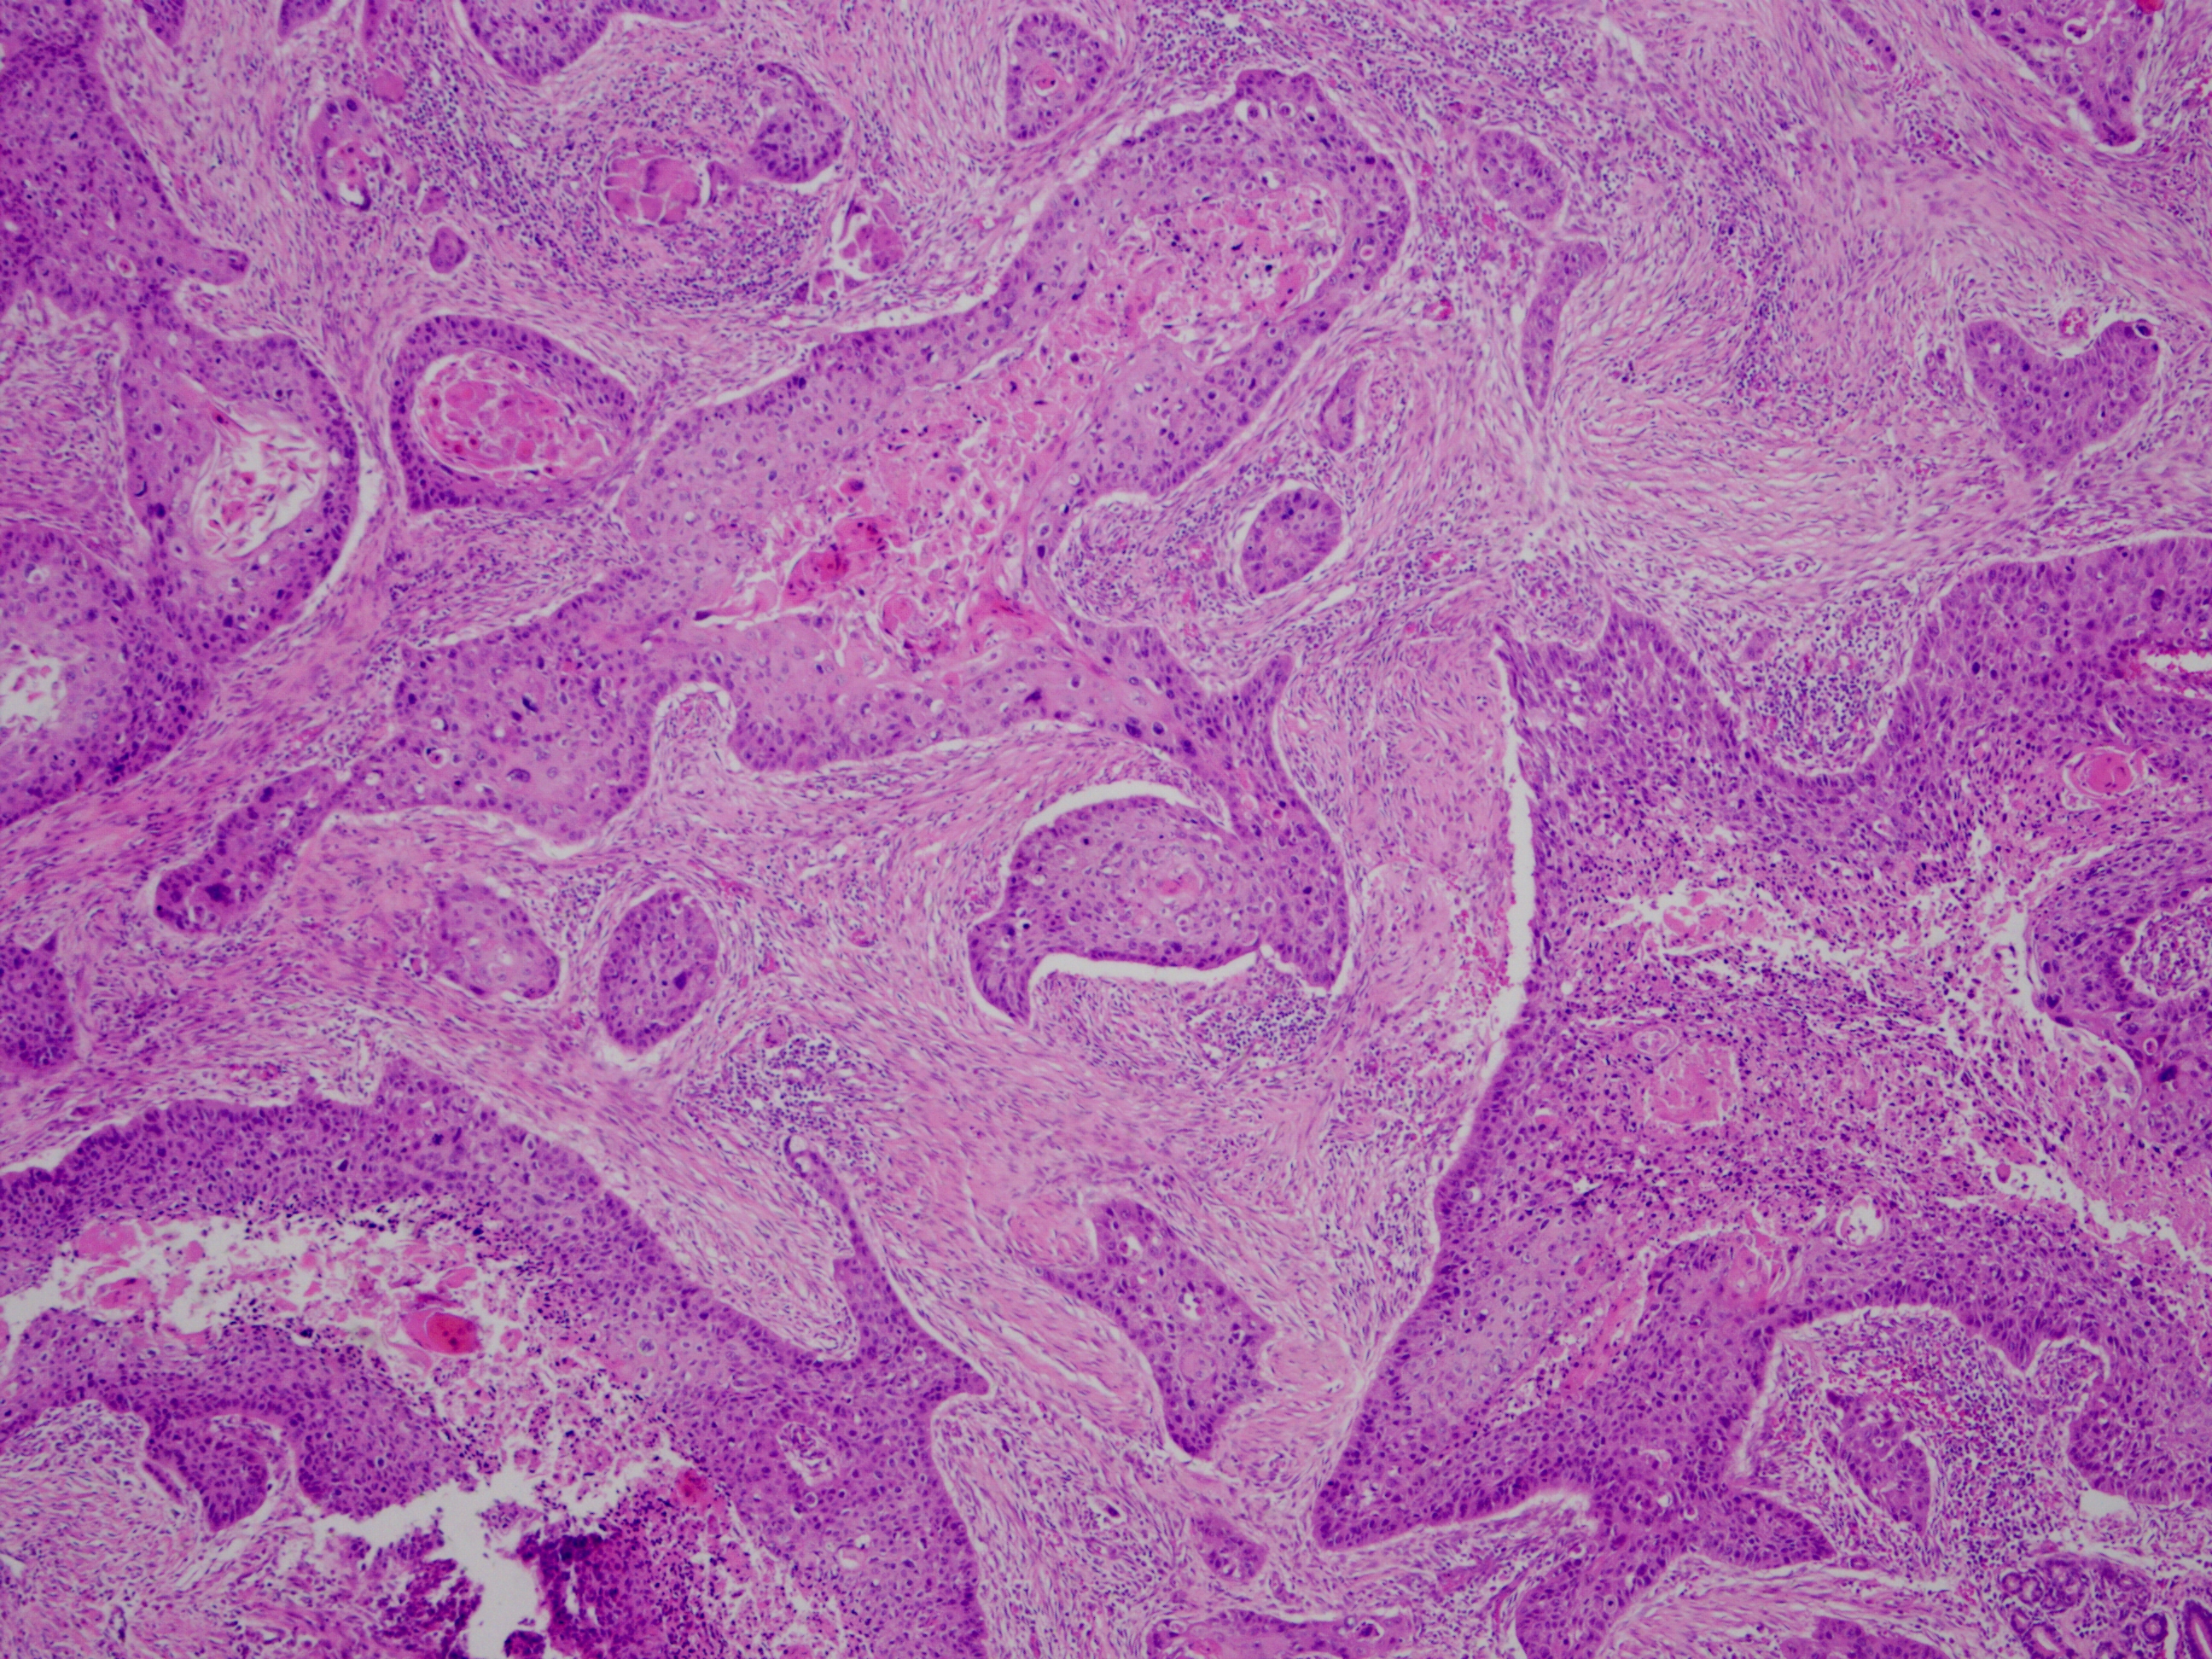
View 1: total magnification 40×.
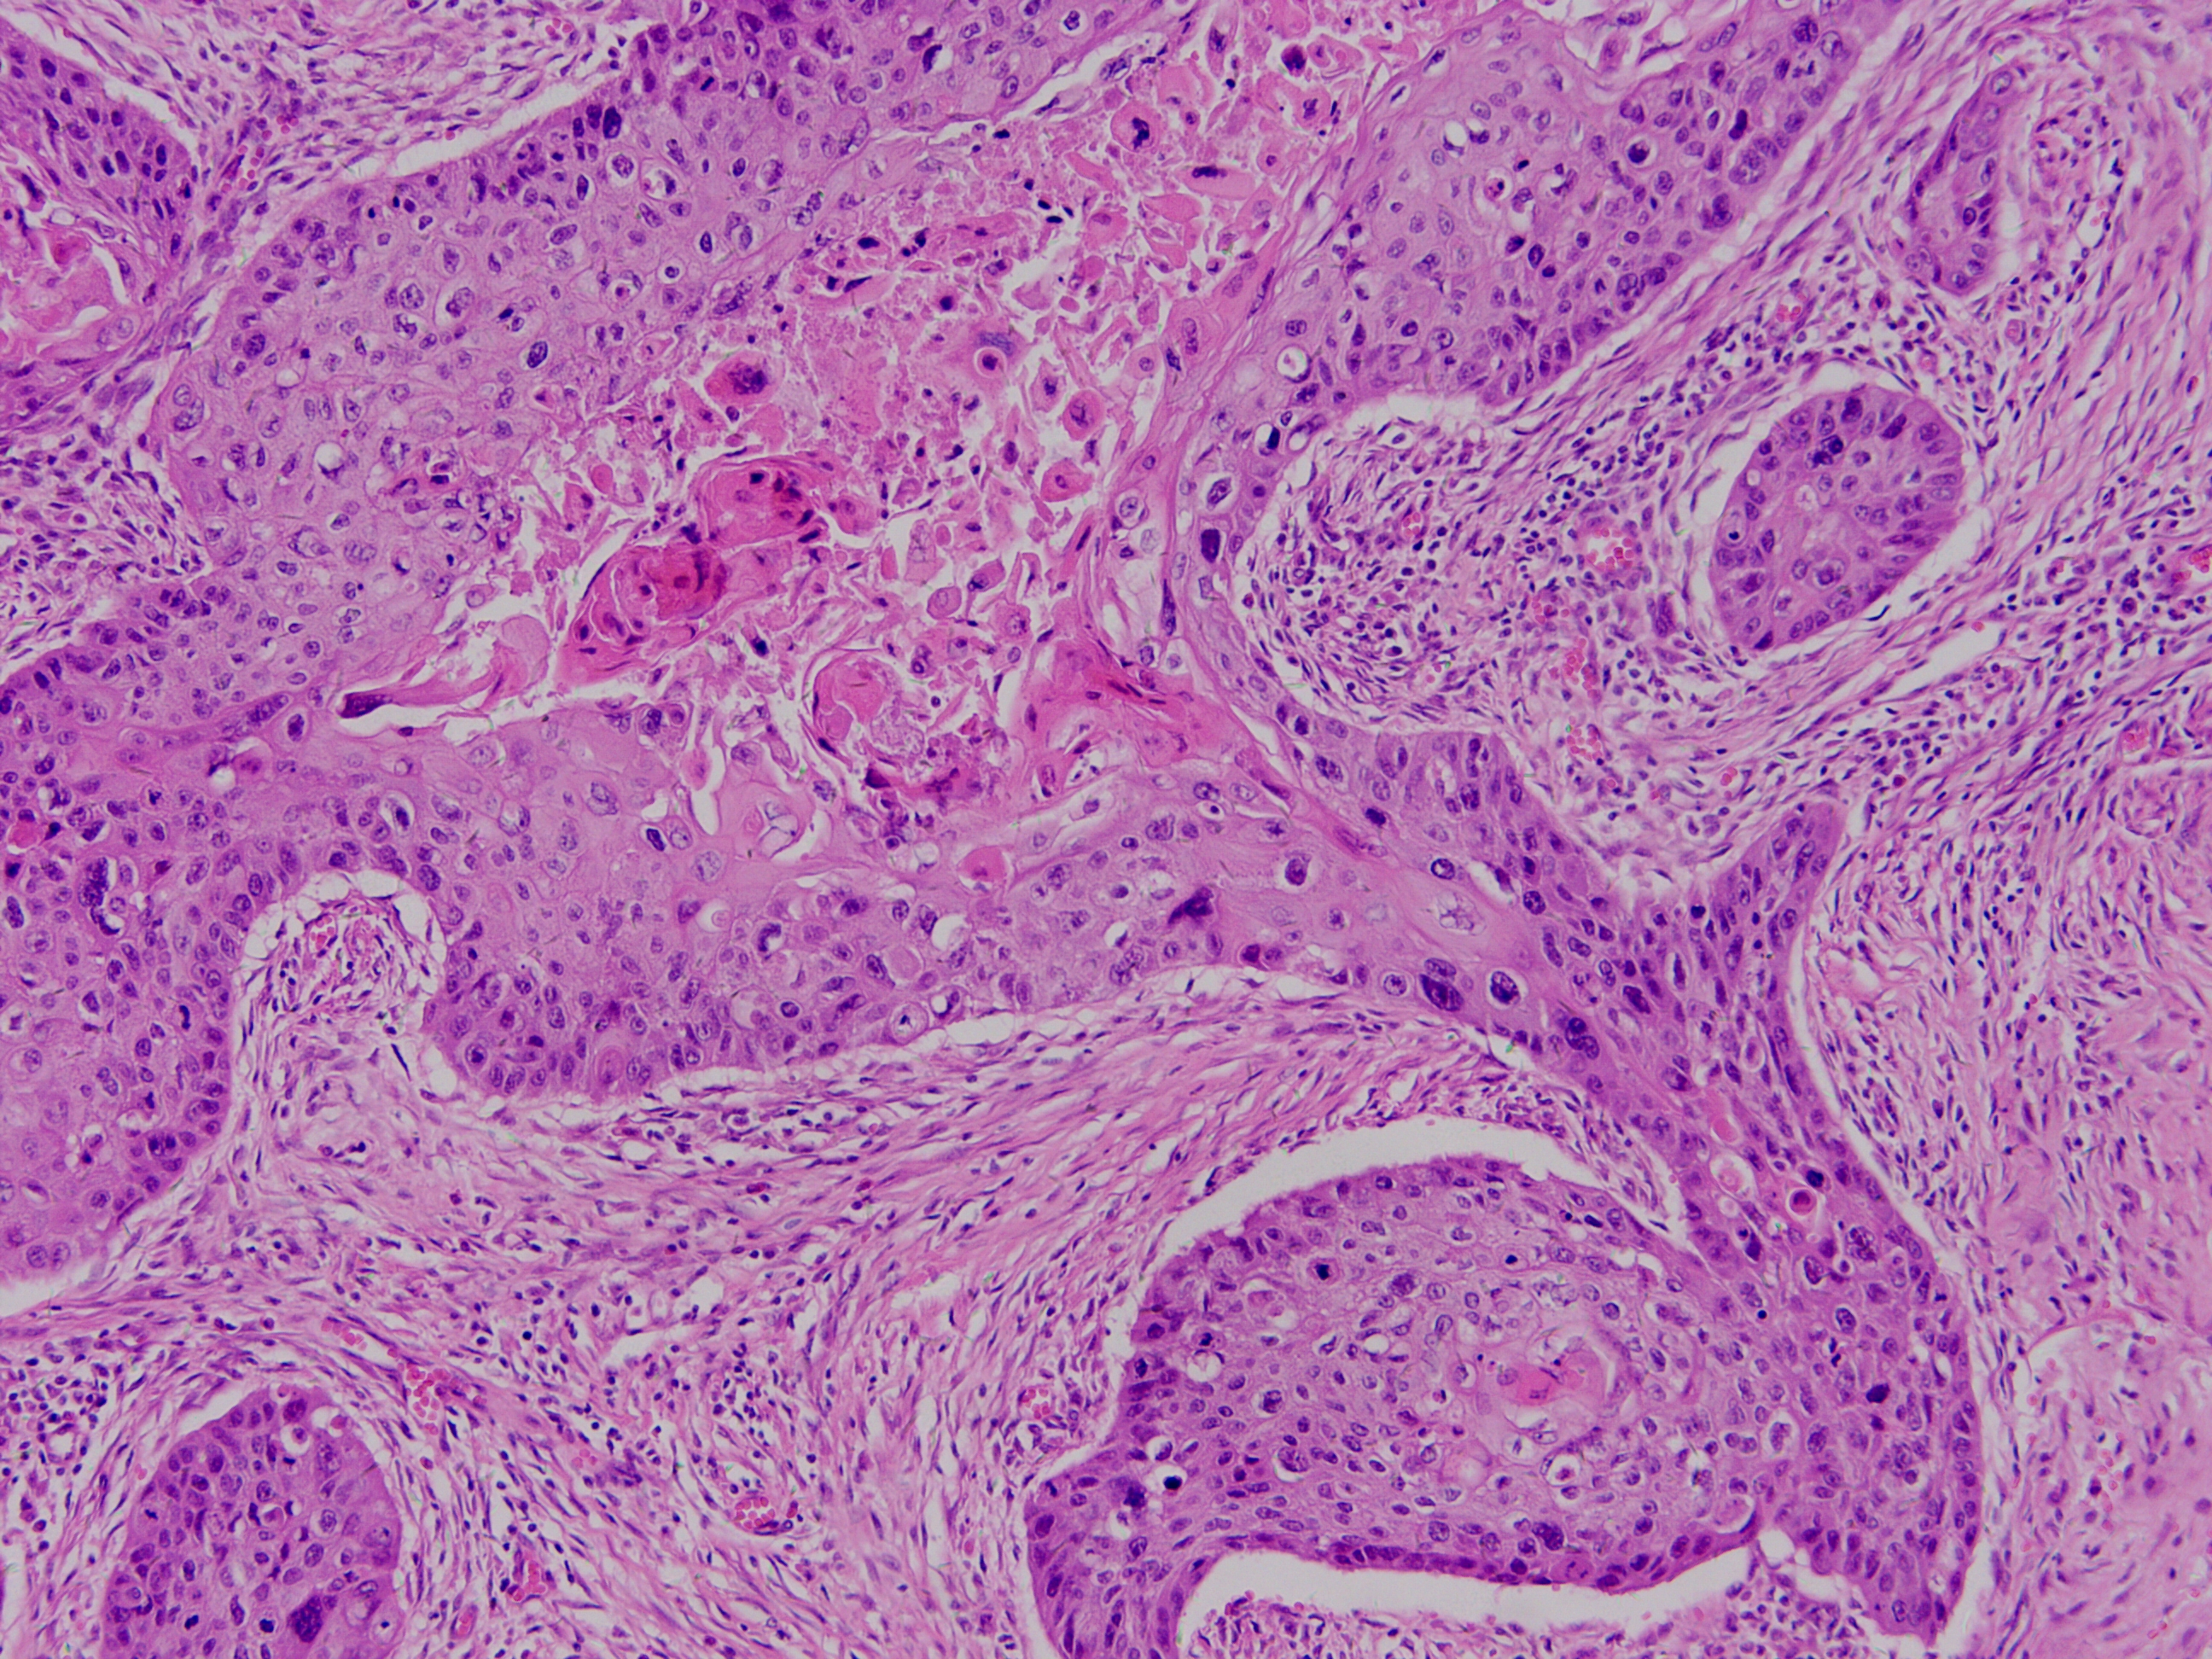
View 2: total magnification 100×.
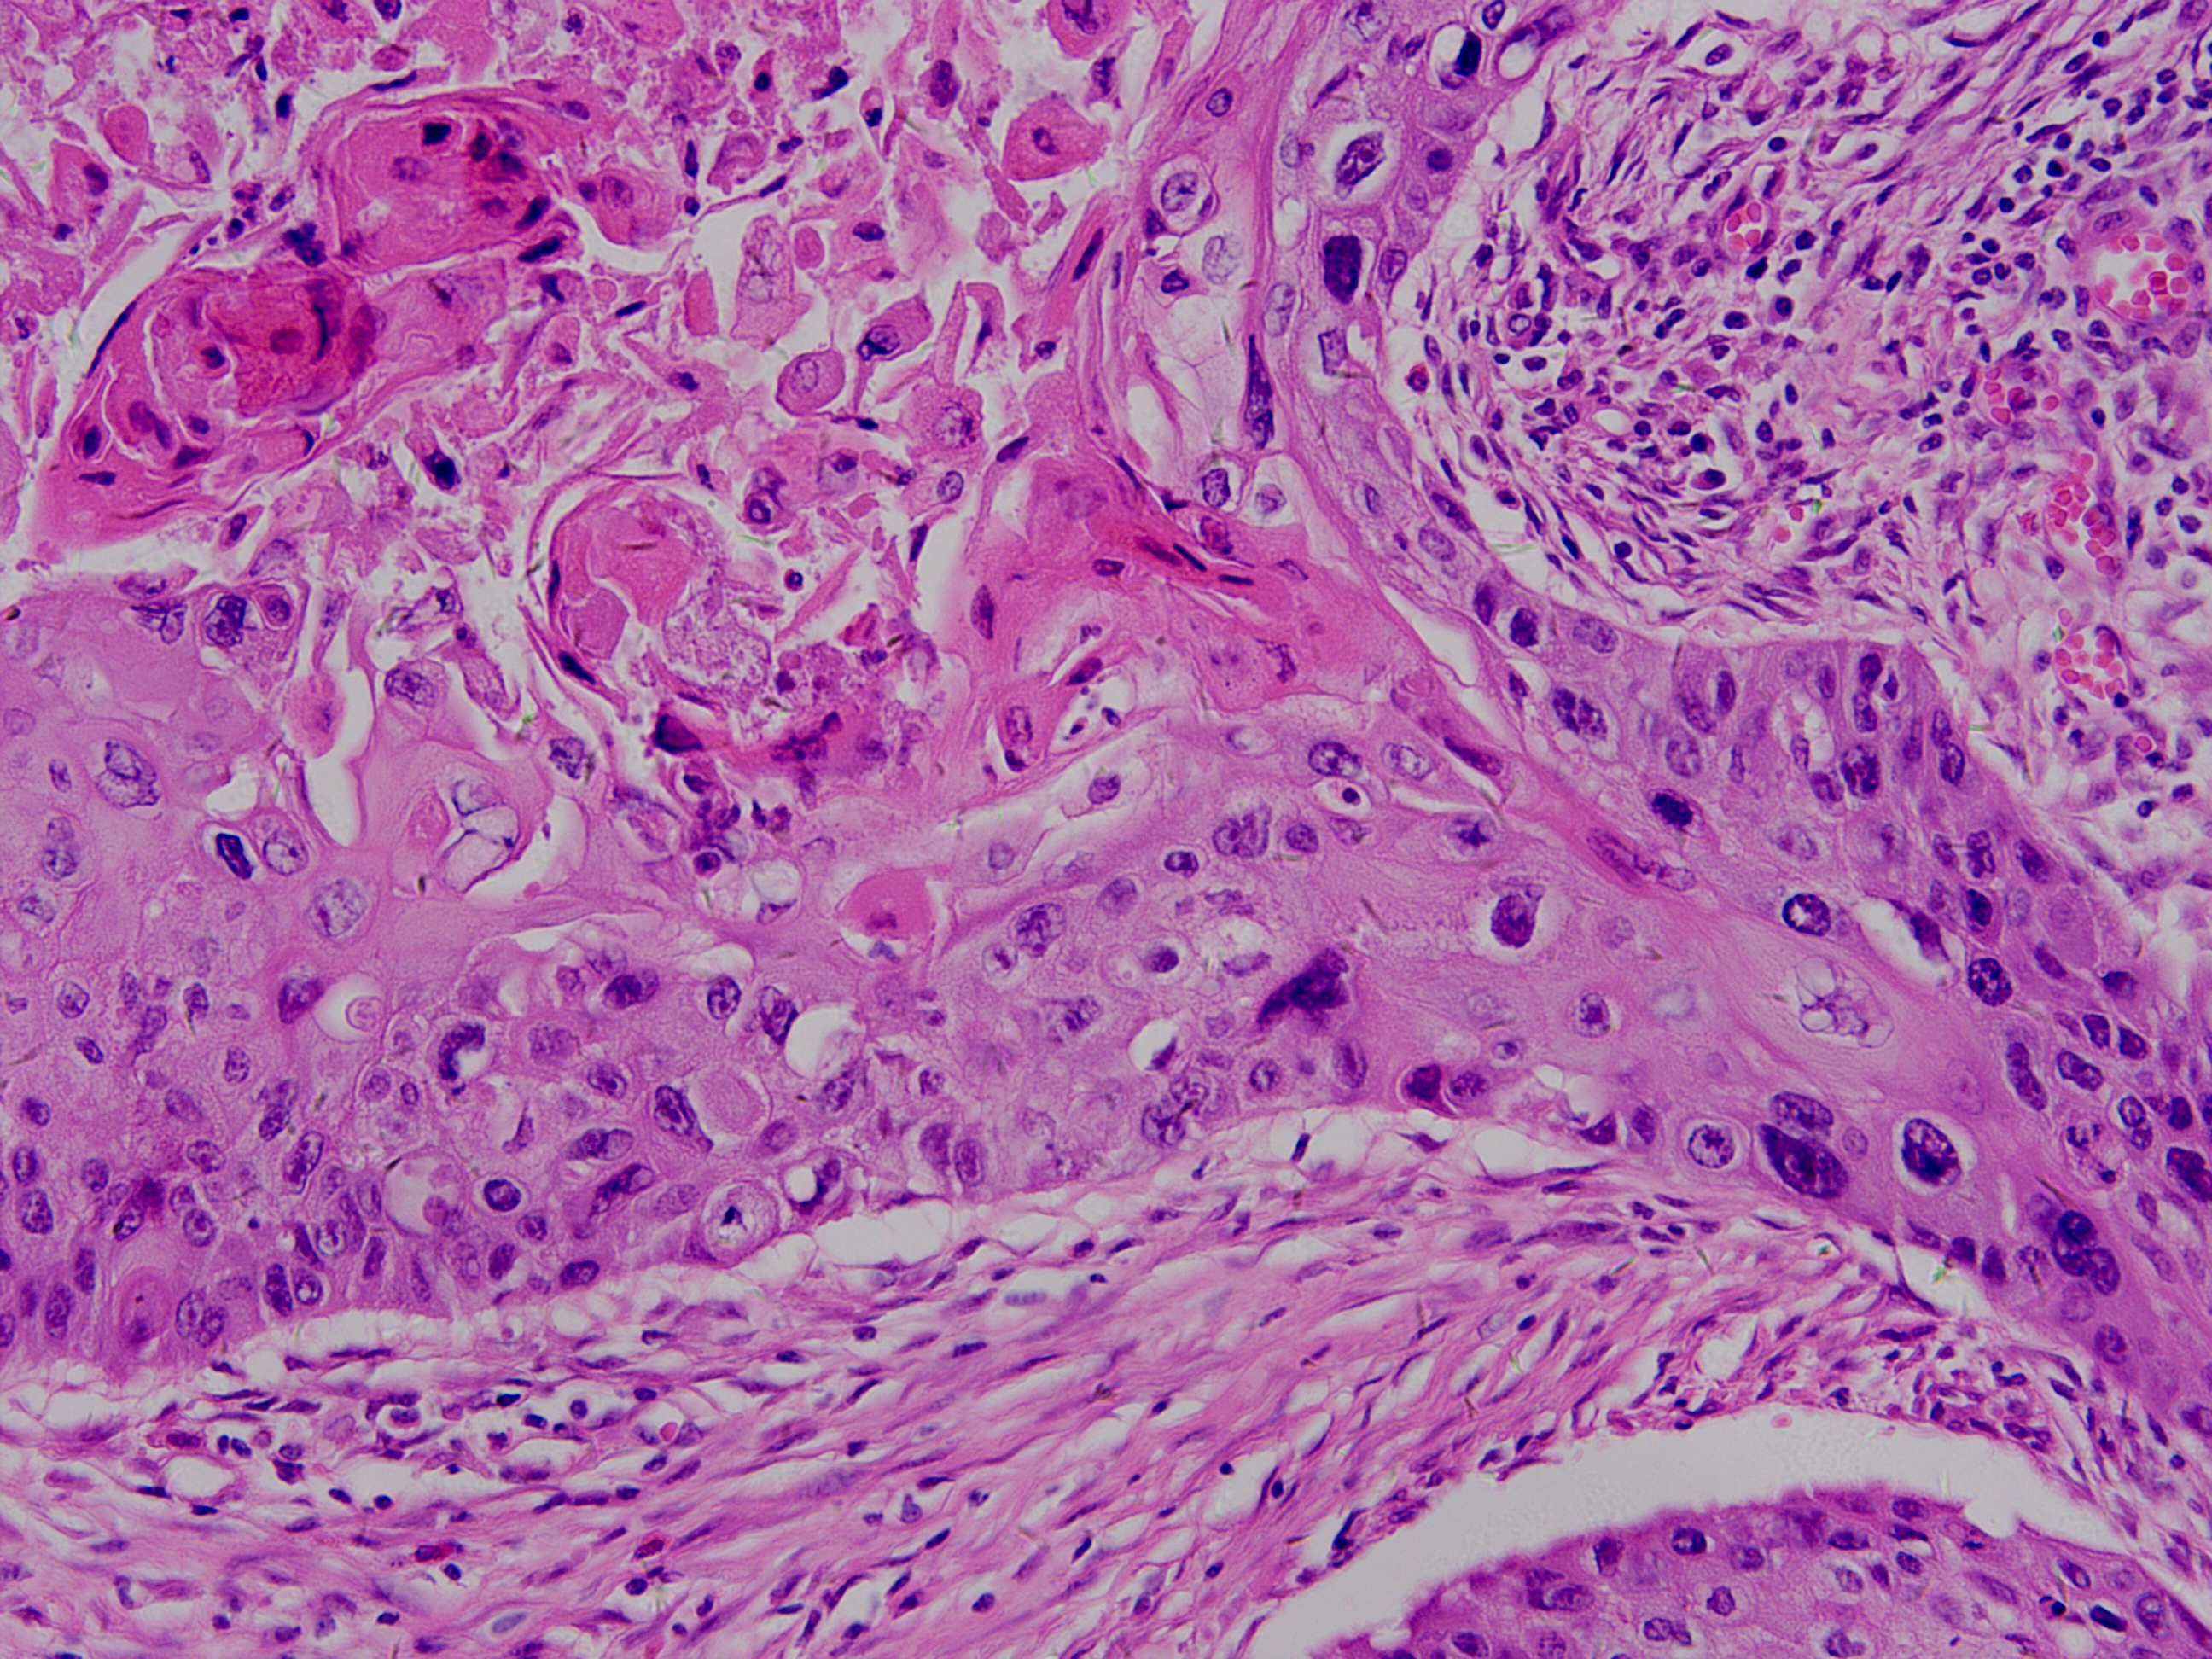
View 3: total magnification 200×.
Three views of one area: a lesion removed from the oropharynx or palate, stained with H&E, showing the core of the tumor.
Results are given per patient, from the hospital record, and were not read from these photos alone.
Diagnosis: squamous cell carcinoma
Histologic grade: moderately differentiated
Perineural invasion (PNI): not noted
Vascular invasion: not noted
Lymph node metastasis: not noted
Resection margin: clear of tumor